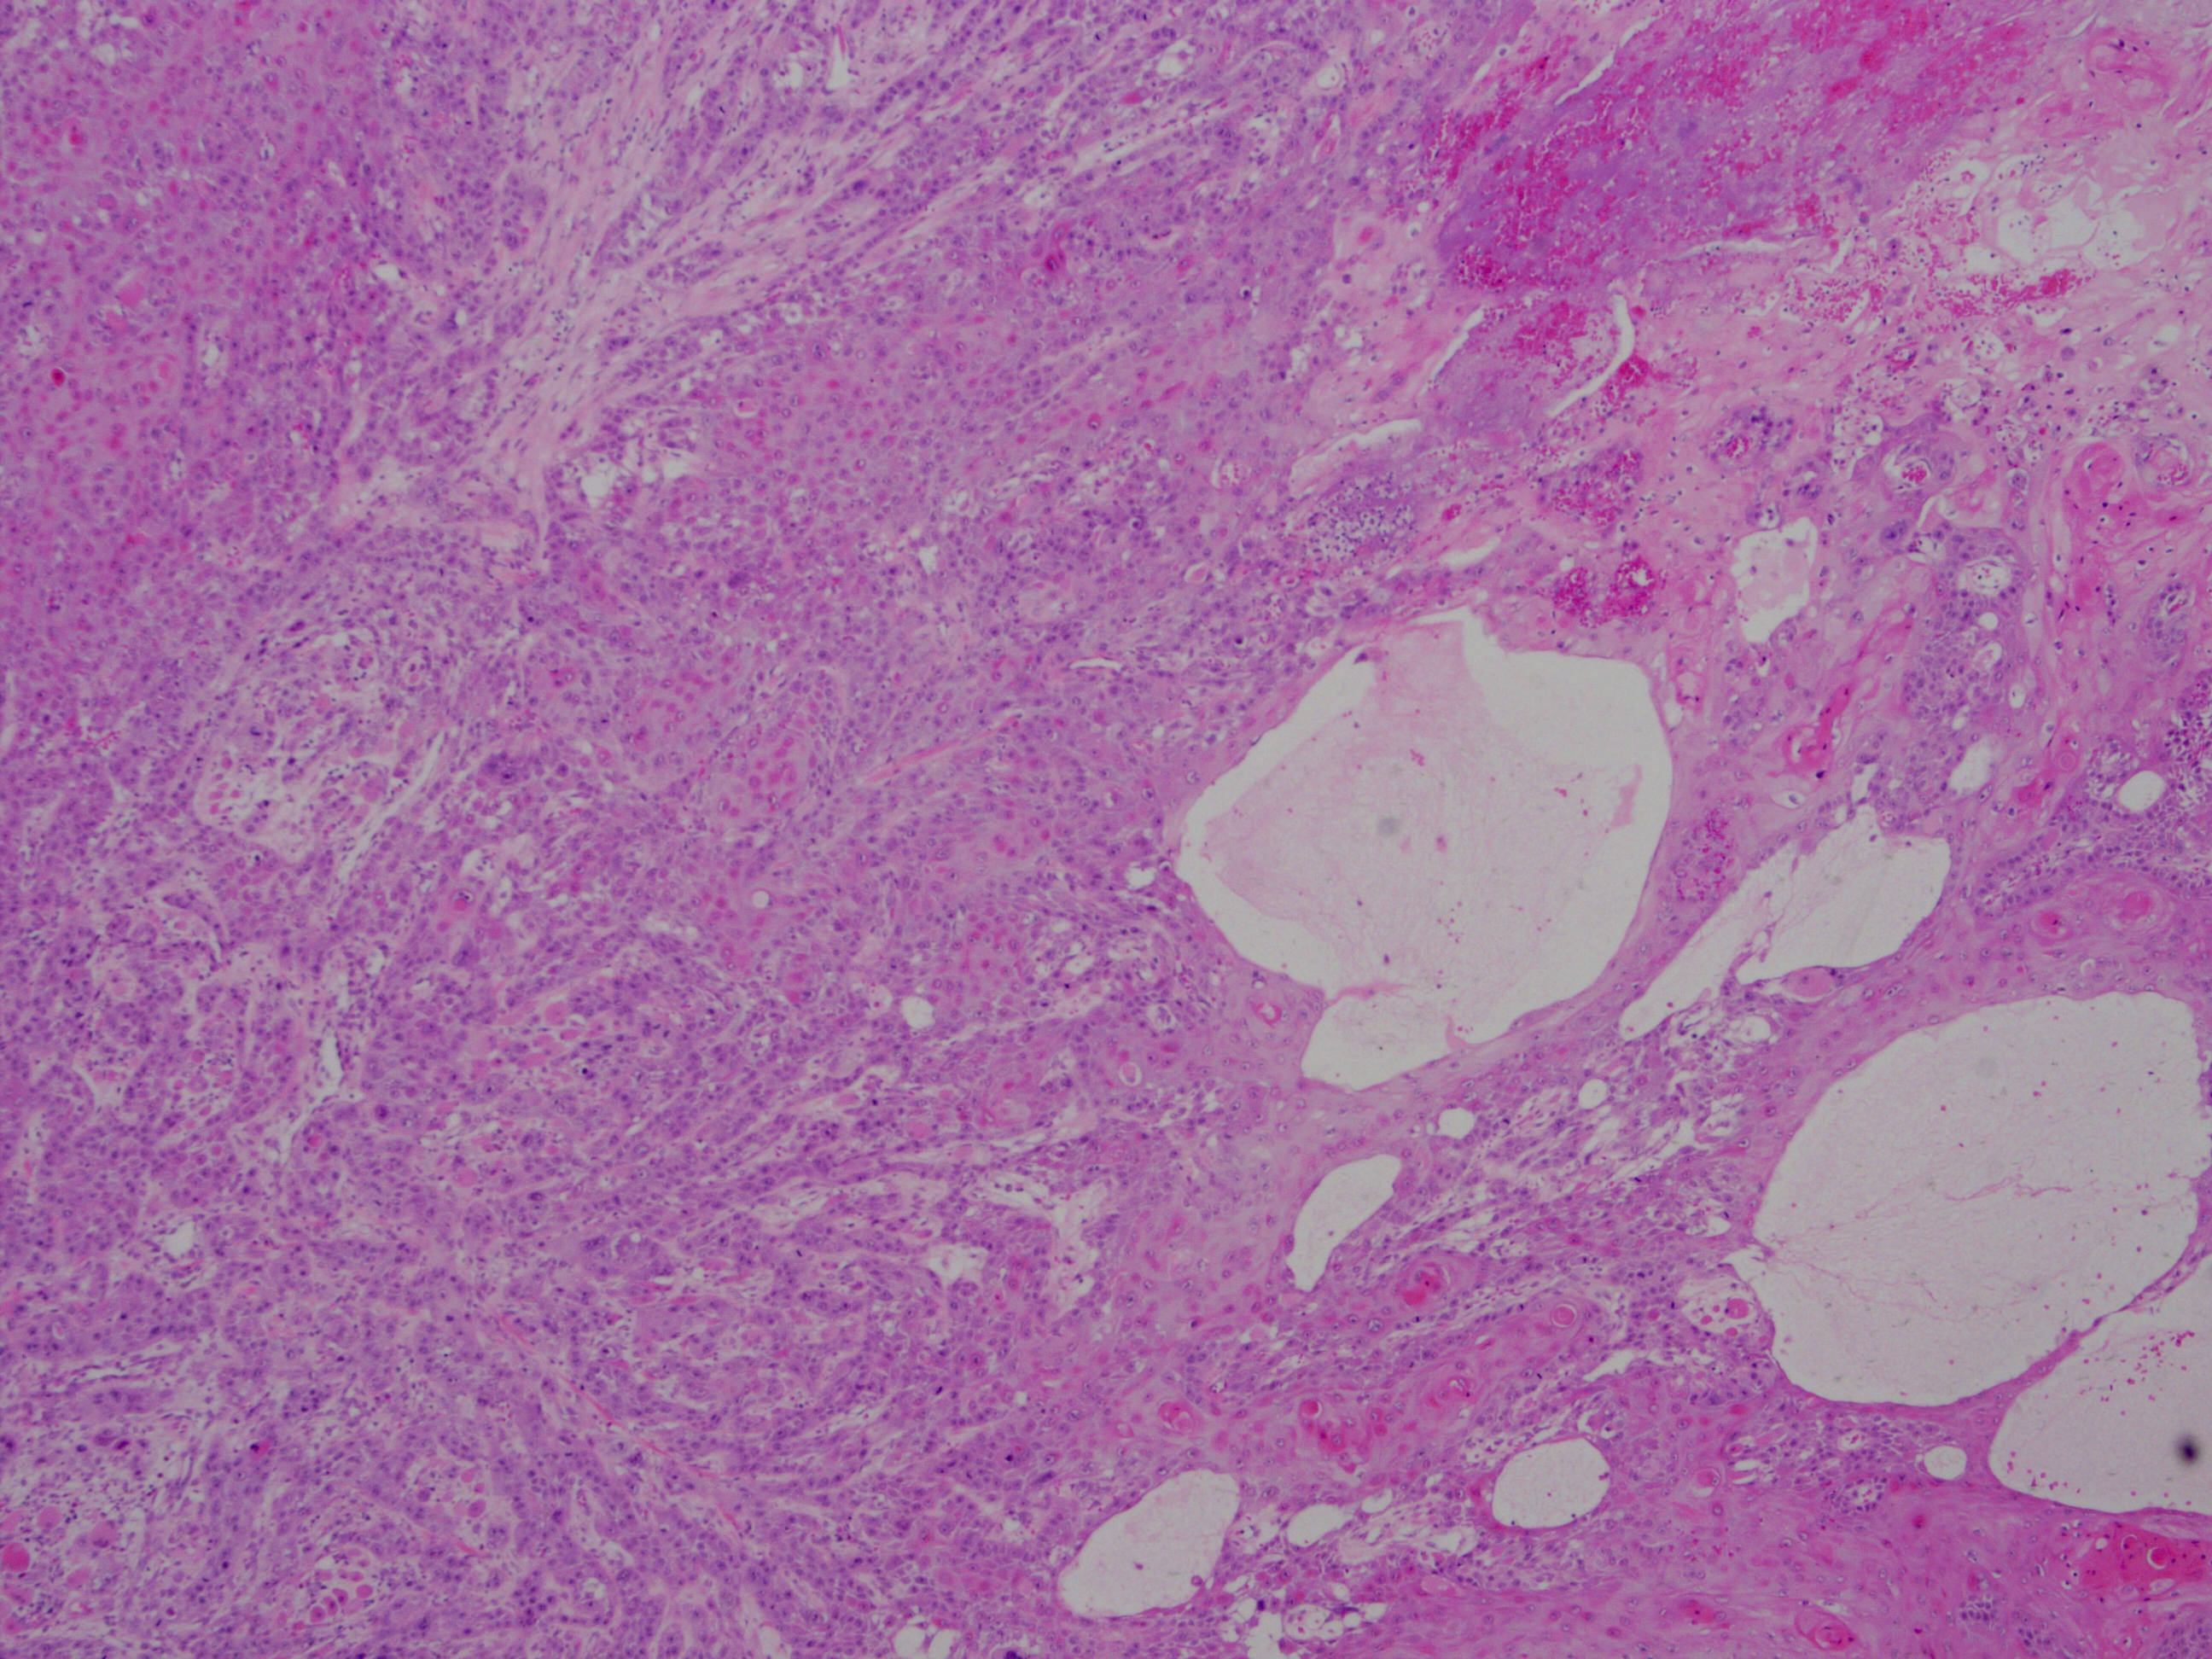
(H&E, original magnification ×40)
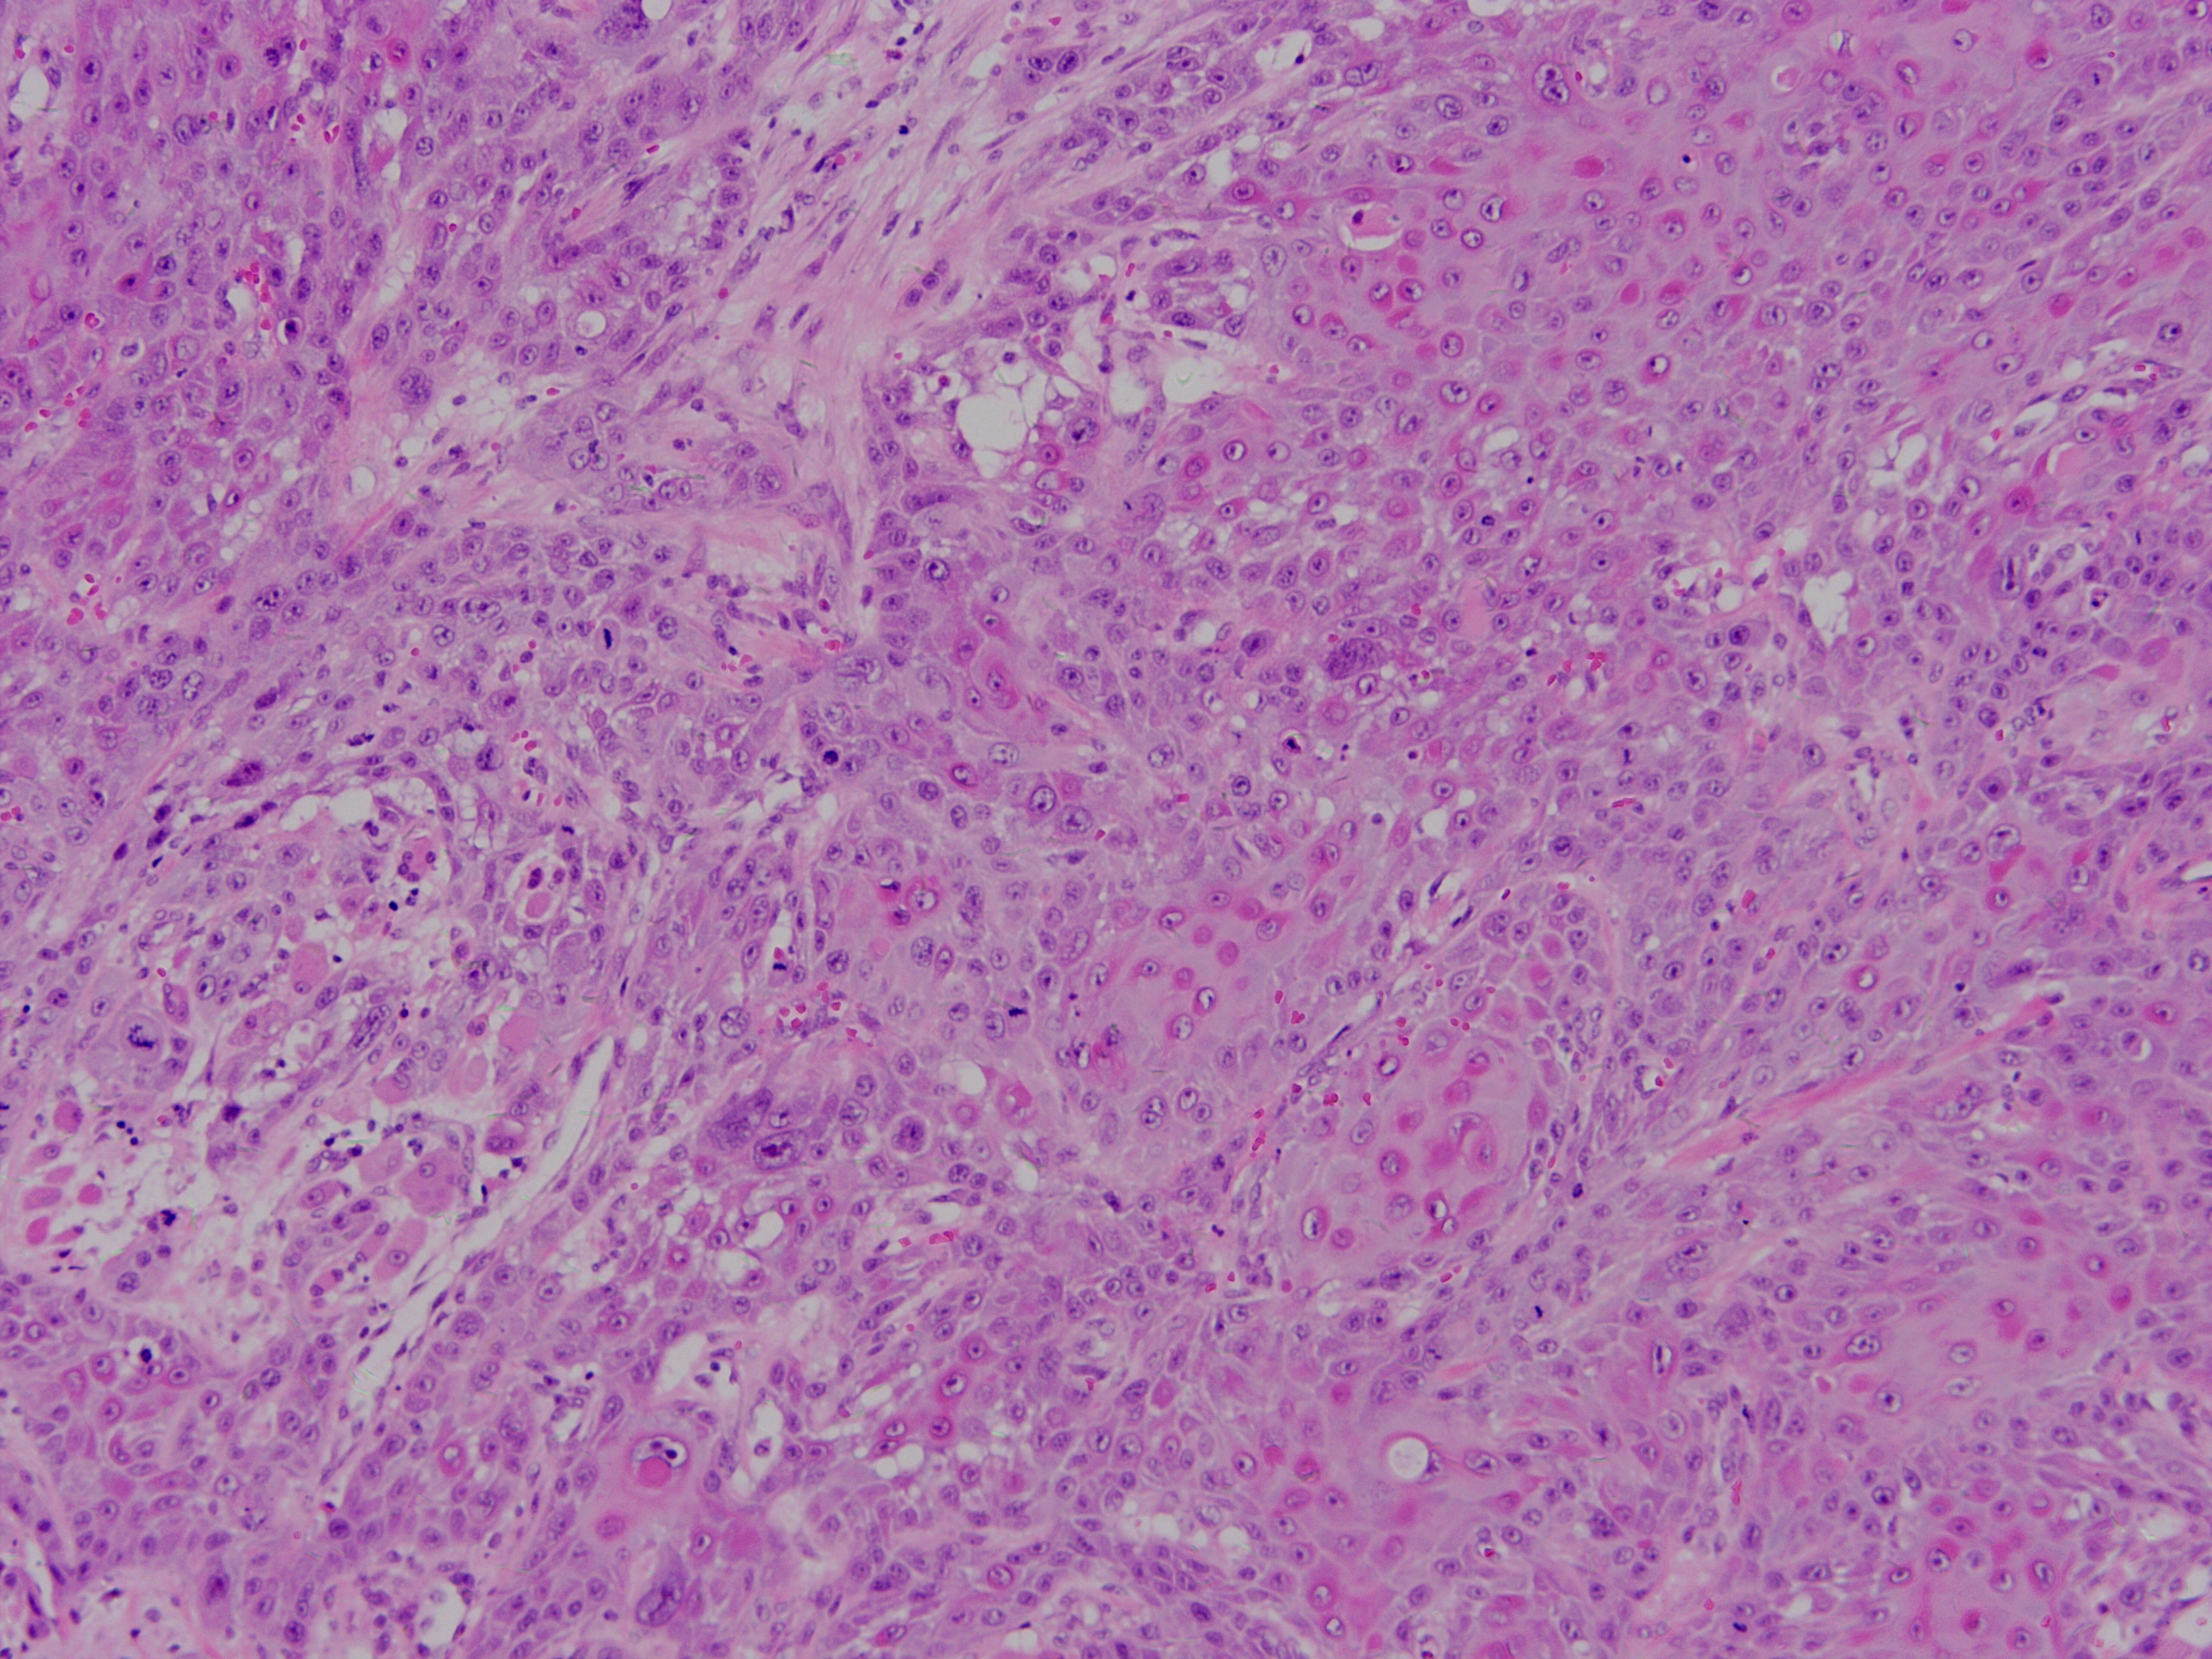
(H&E, original magnification ×100)
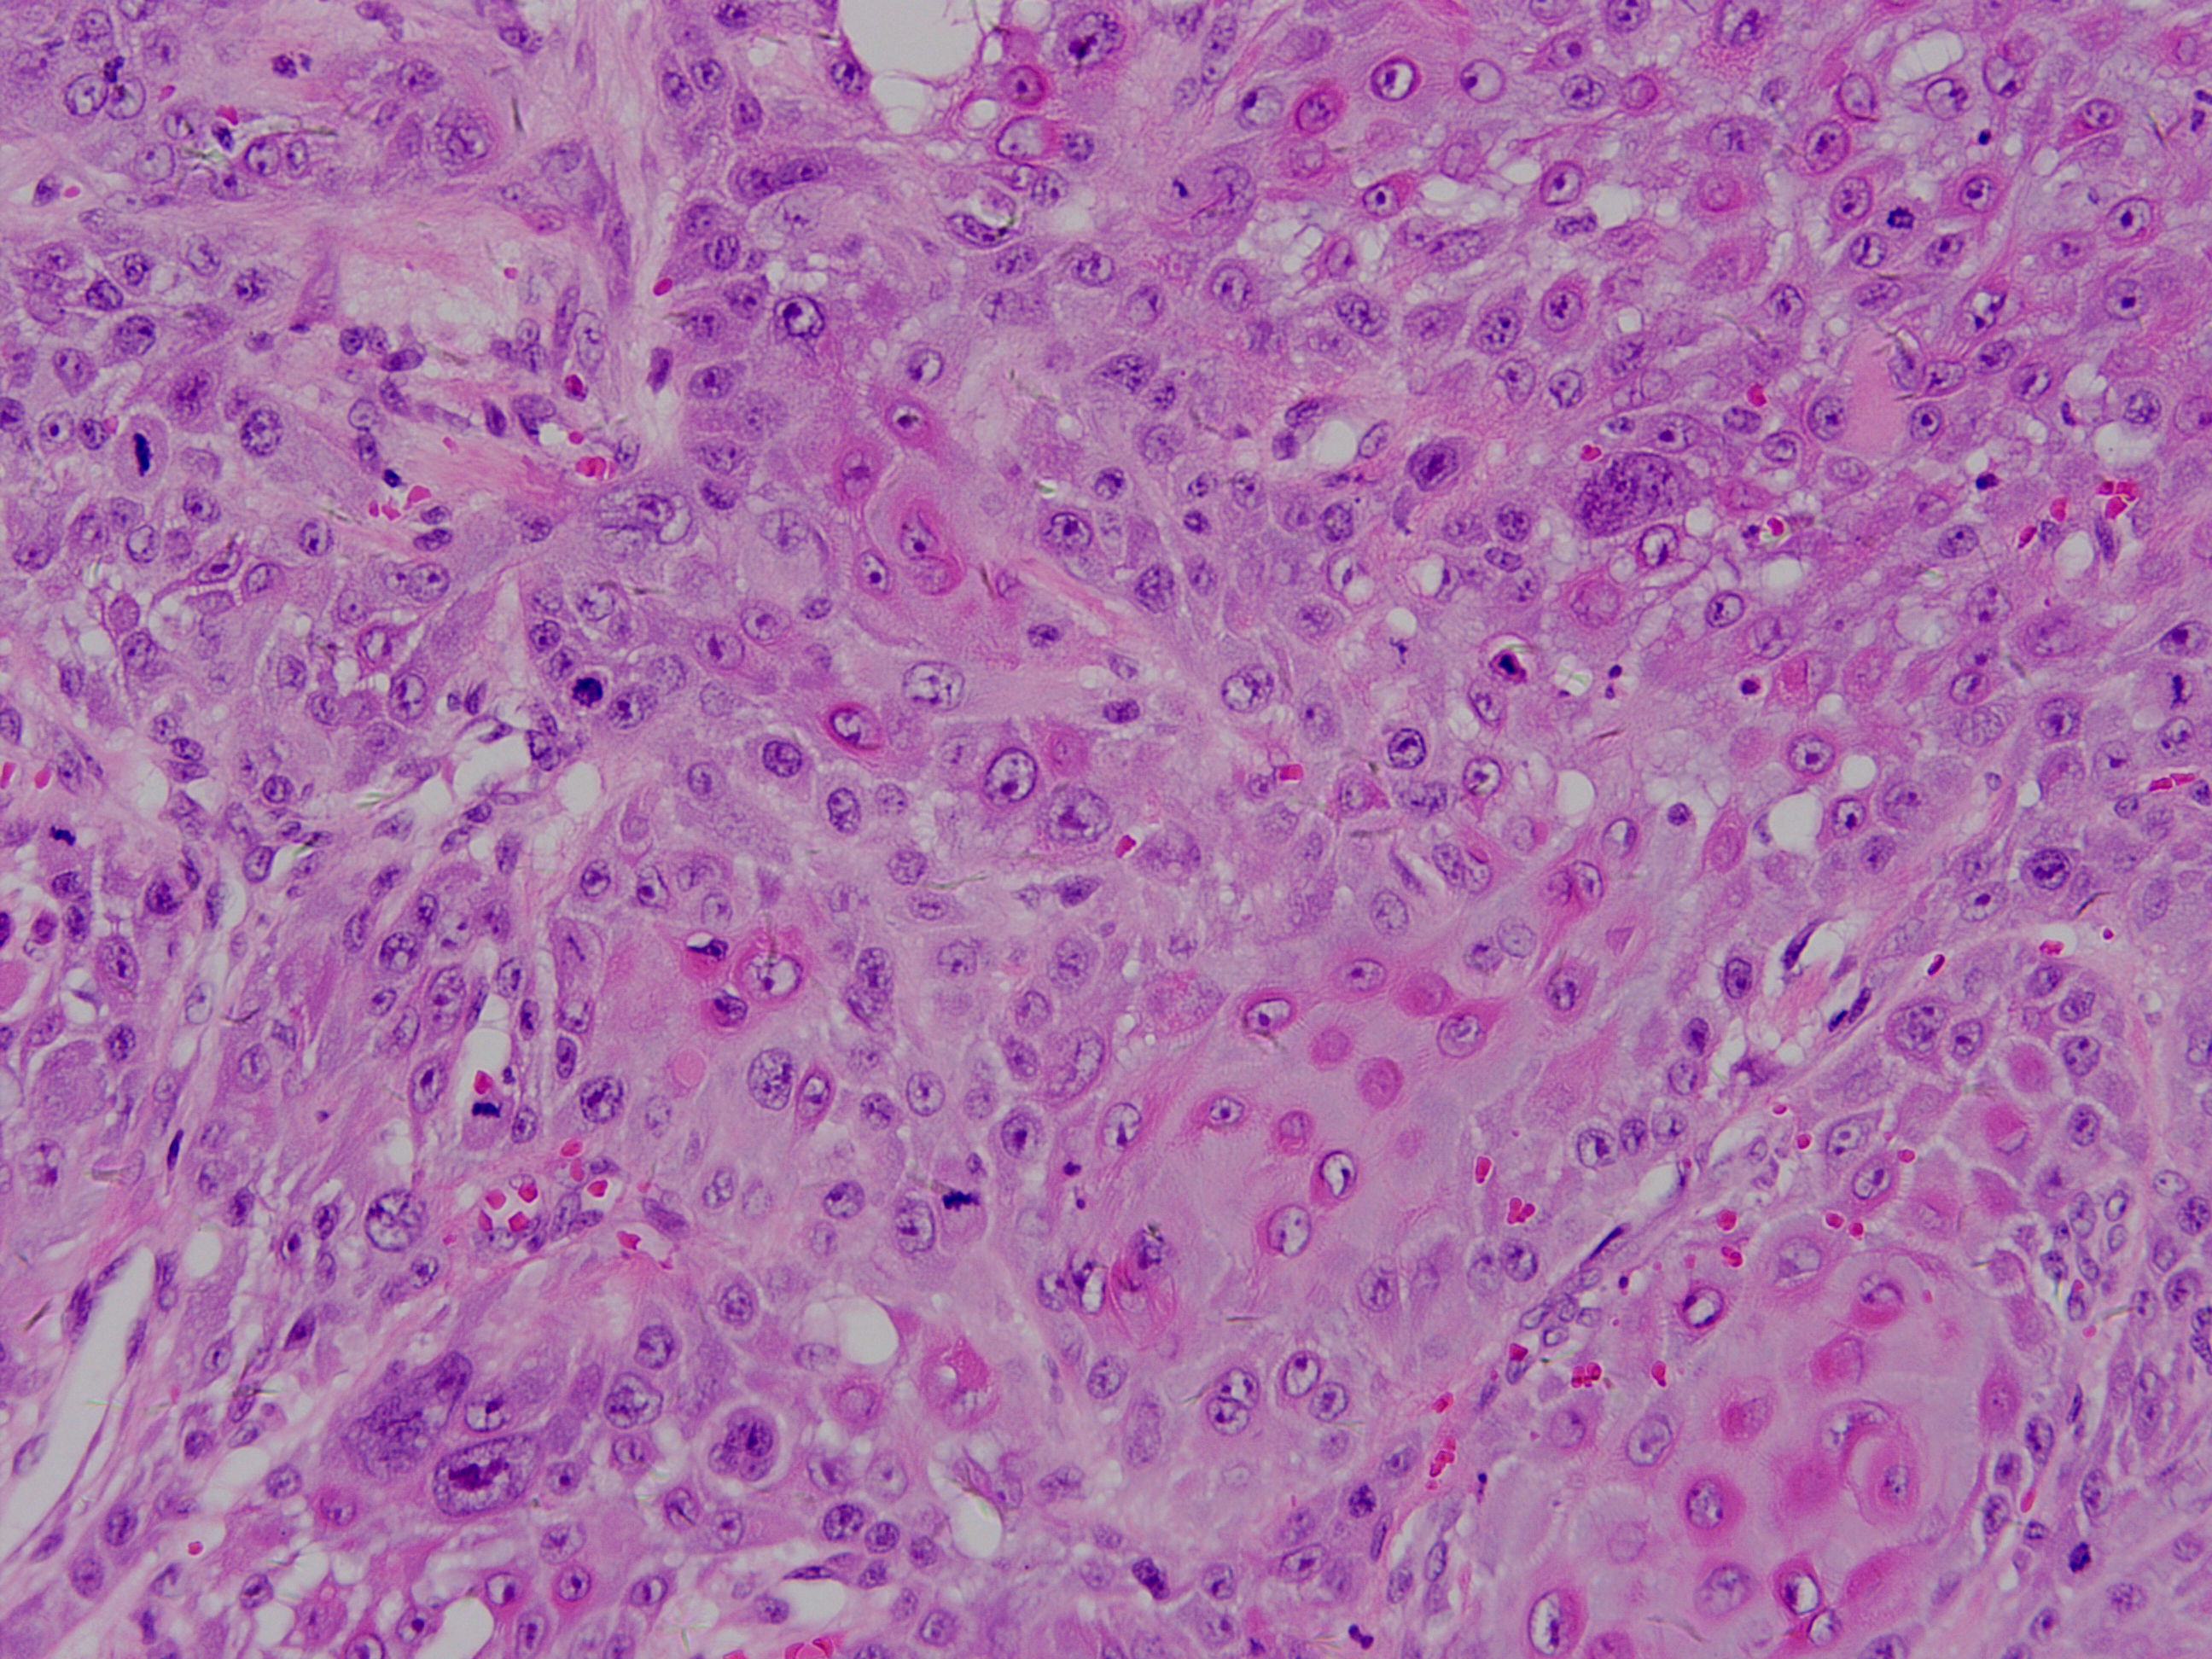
(H&E, original magnification ×200)
Three views of one area: a lesion removed from the tongue, stained with H&E, showing the central part of the tumor.
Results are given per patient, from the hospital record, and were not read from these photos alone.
The recorded diagnosis is moderately differentiated squamous cell carcinoma (G2). The record also documents perineural invasion (PNI). There is no record of vascular invasion or regional lymph node metastasis. The record gives the surgical margin as clear of tumor.